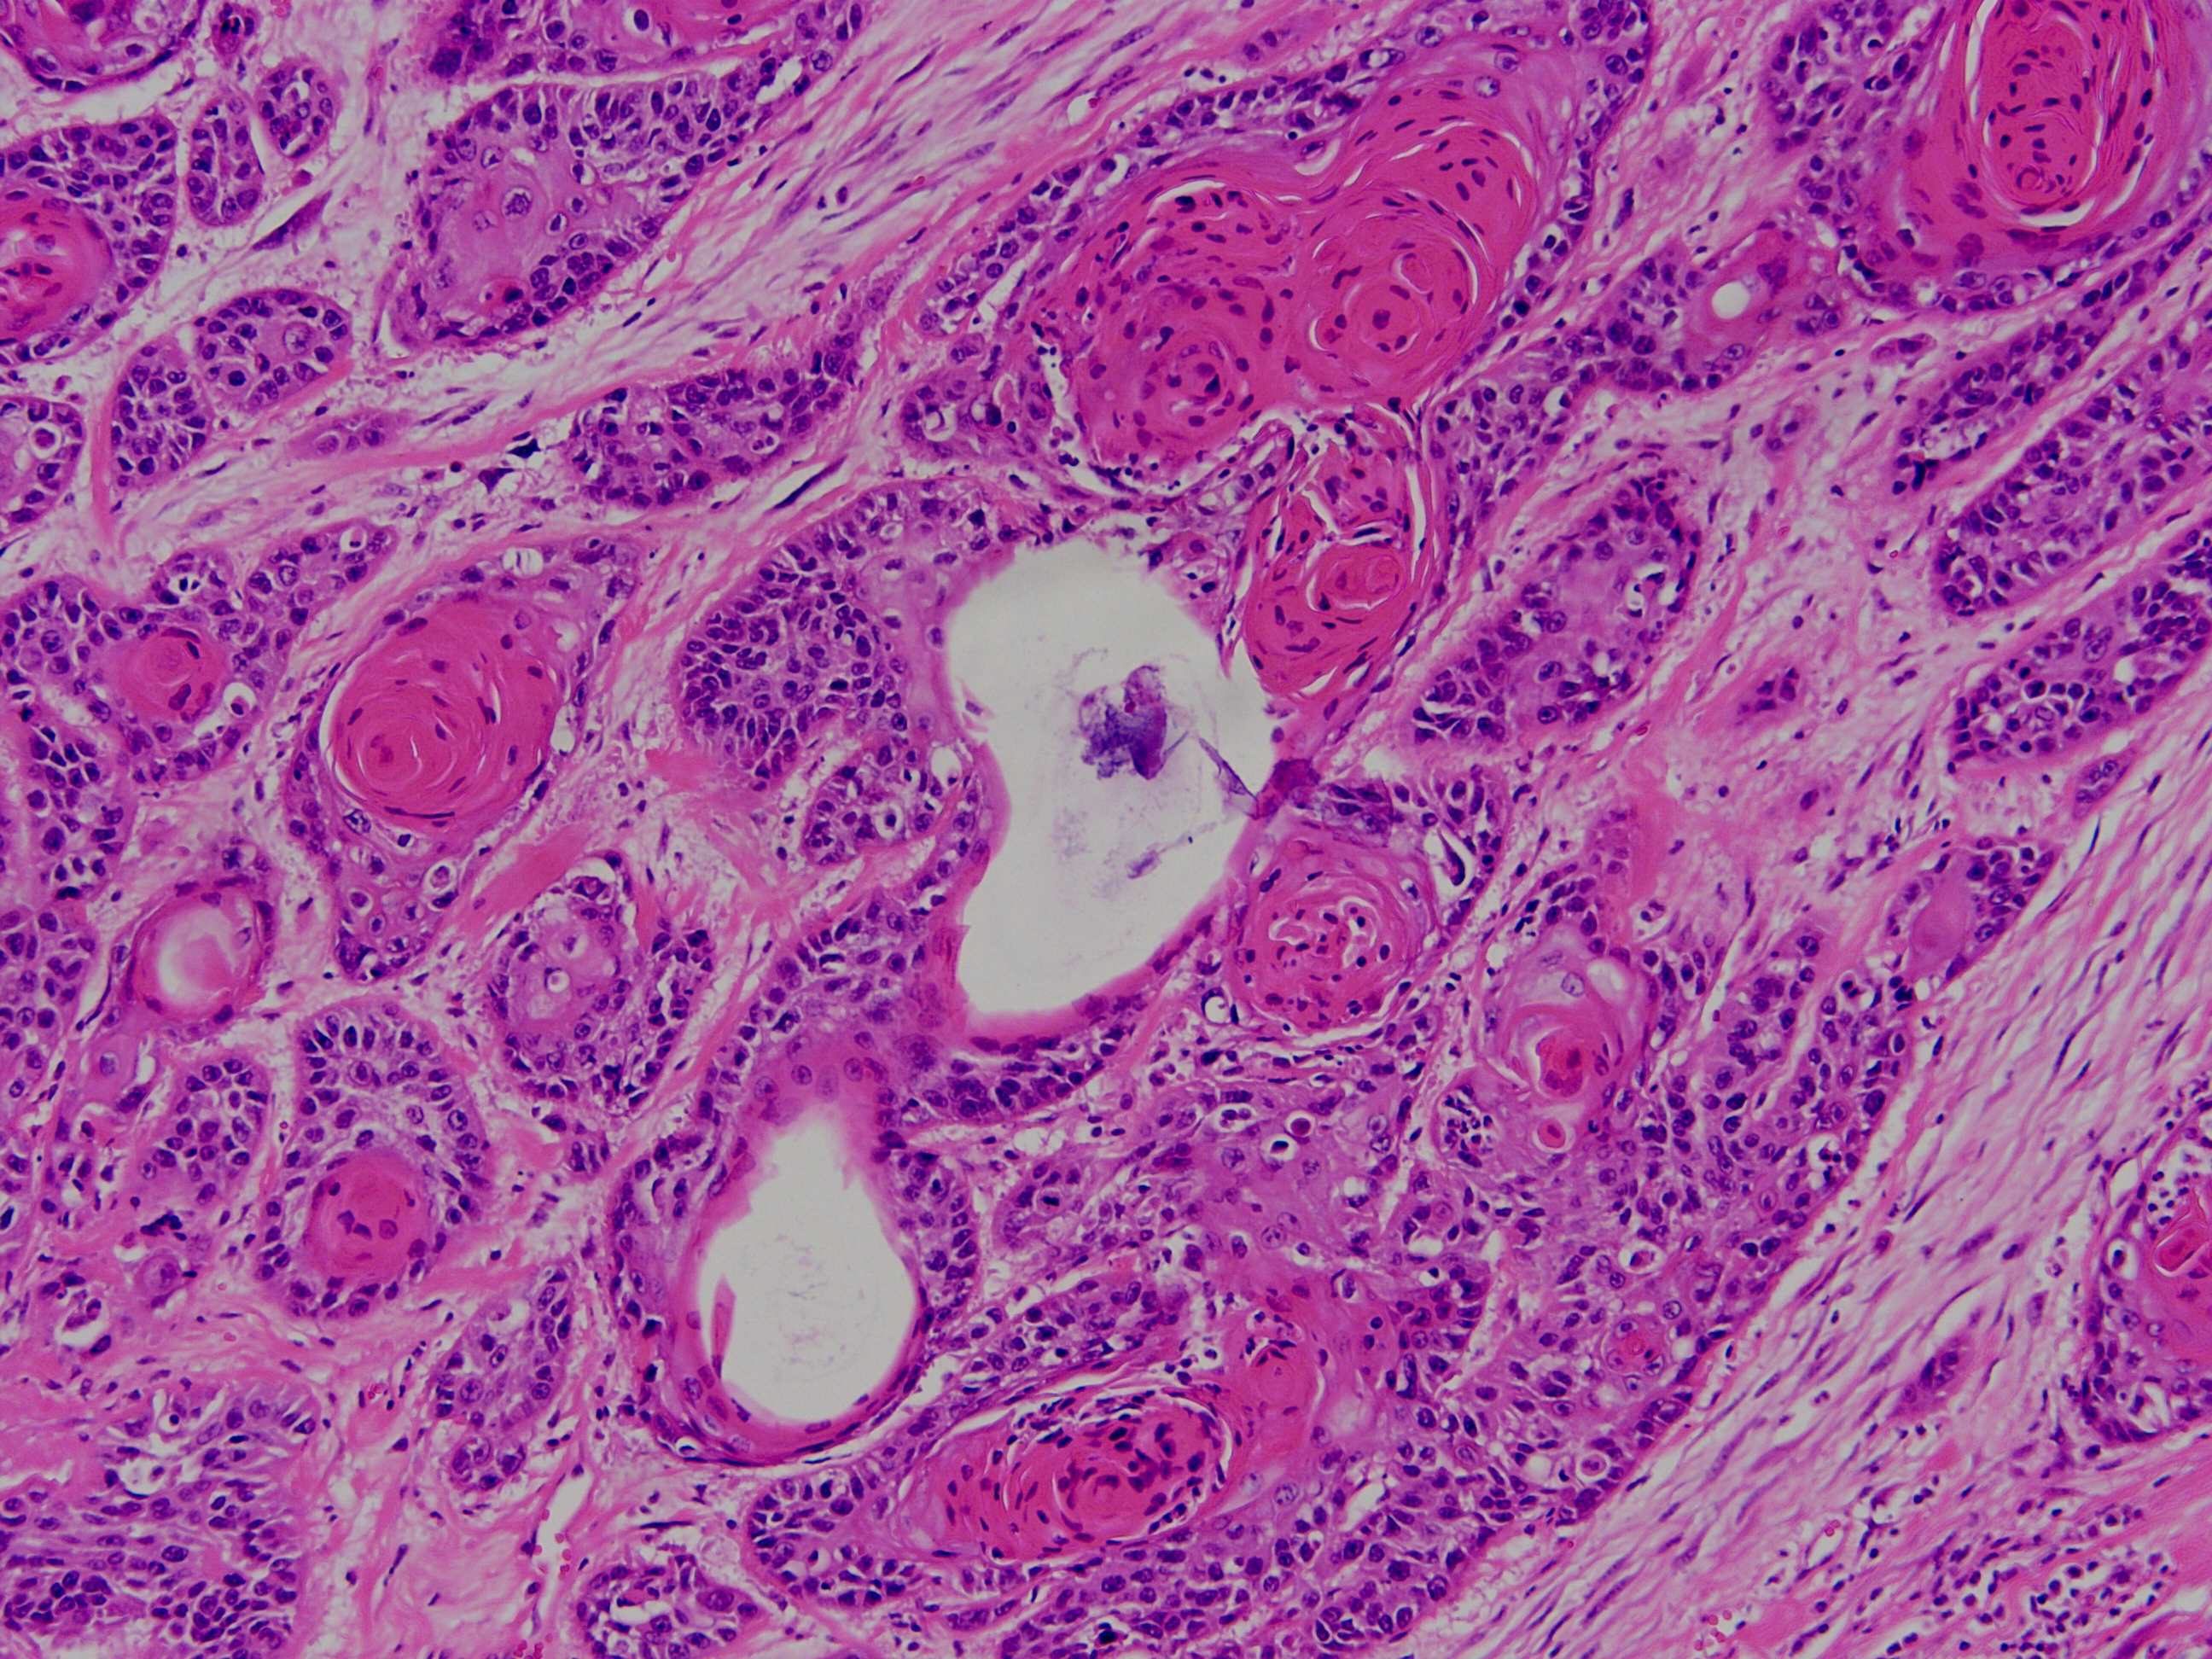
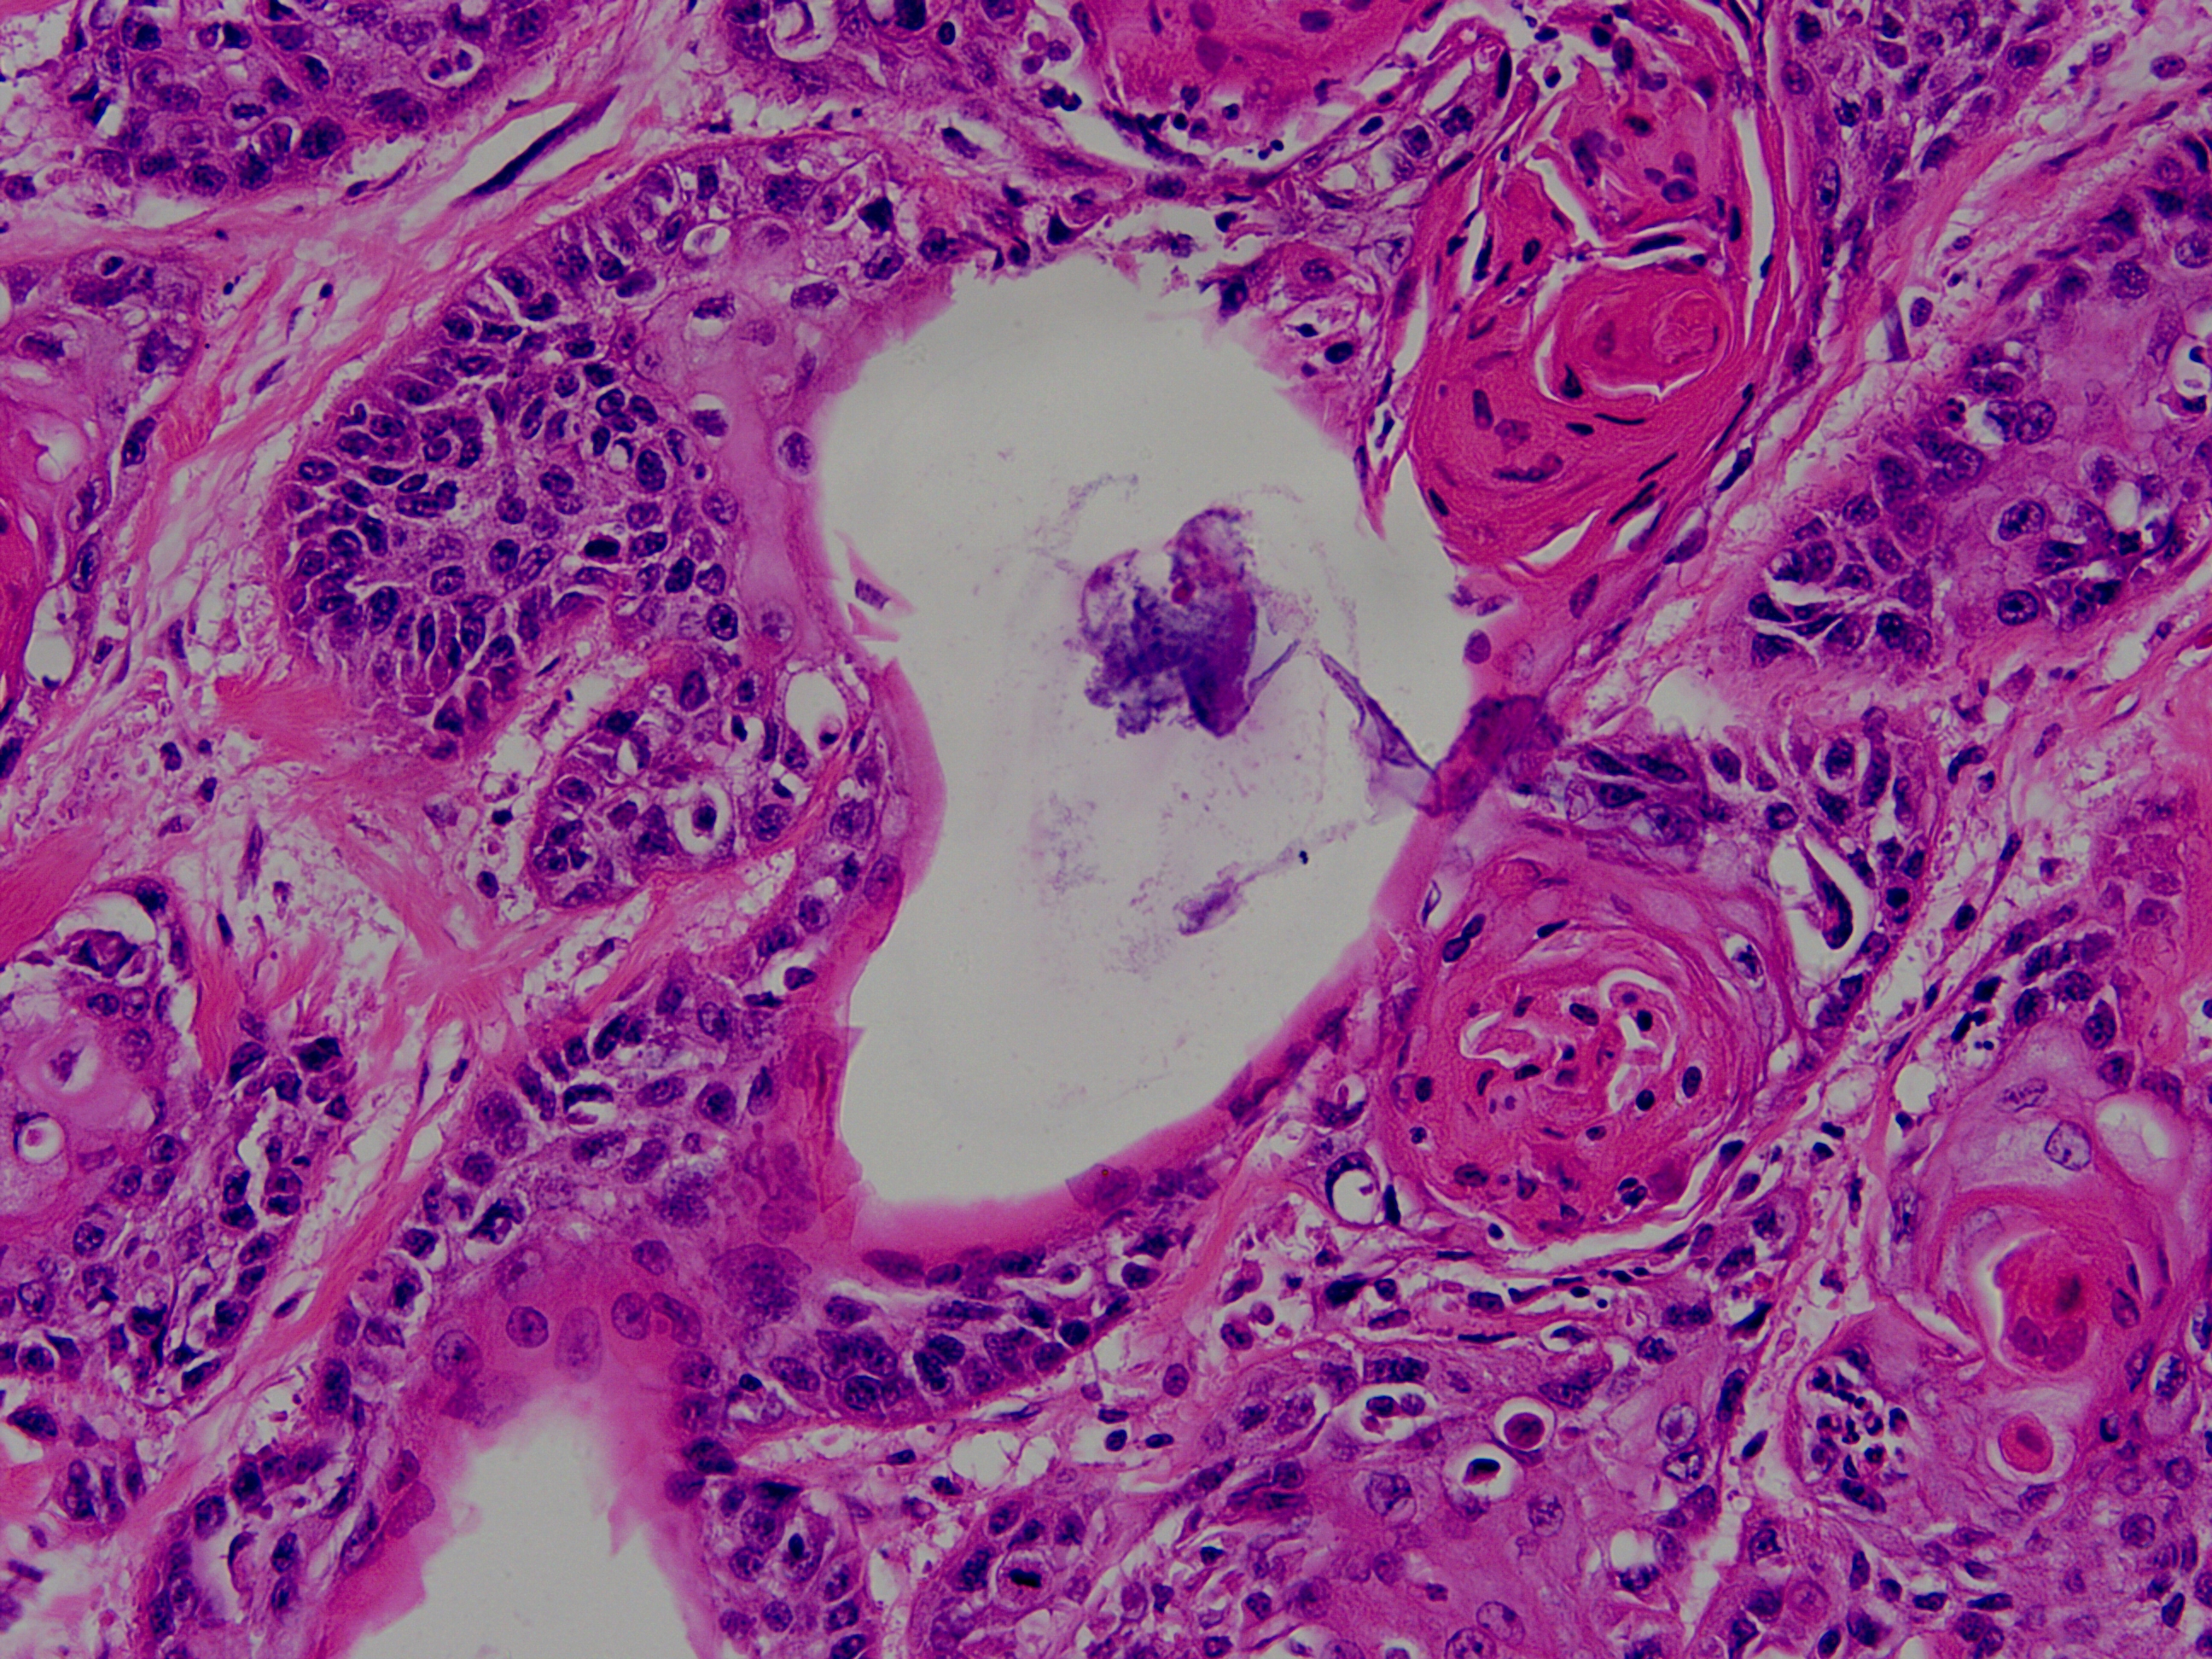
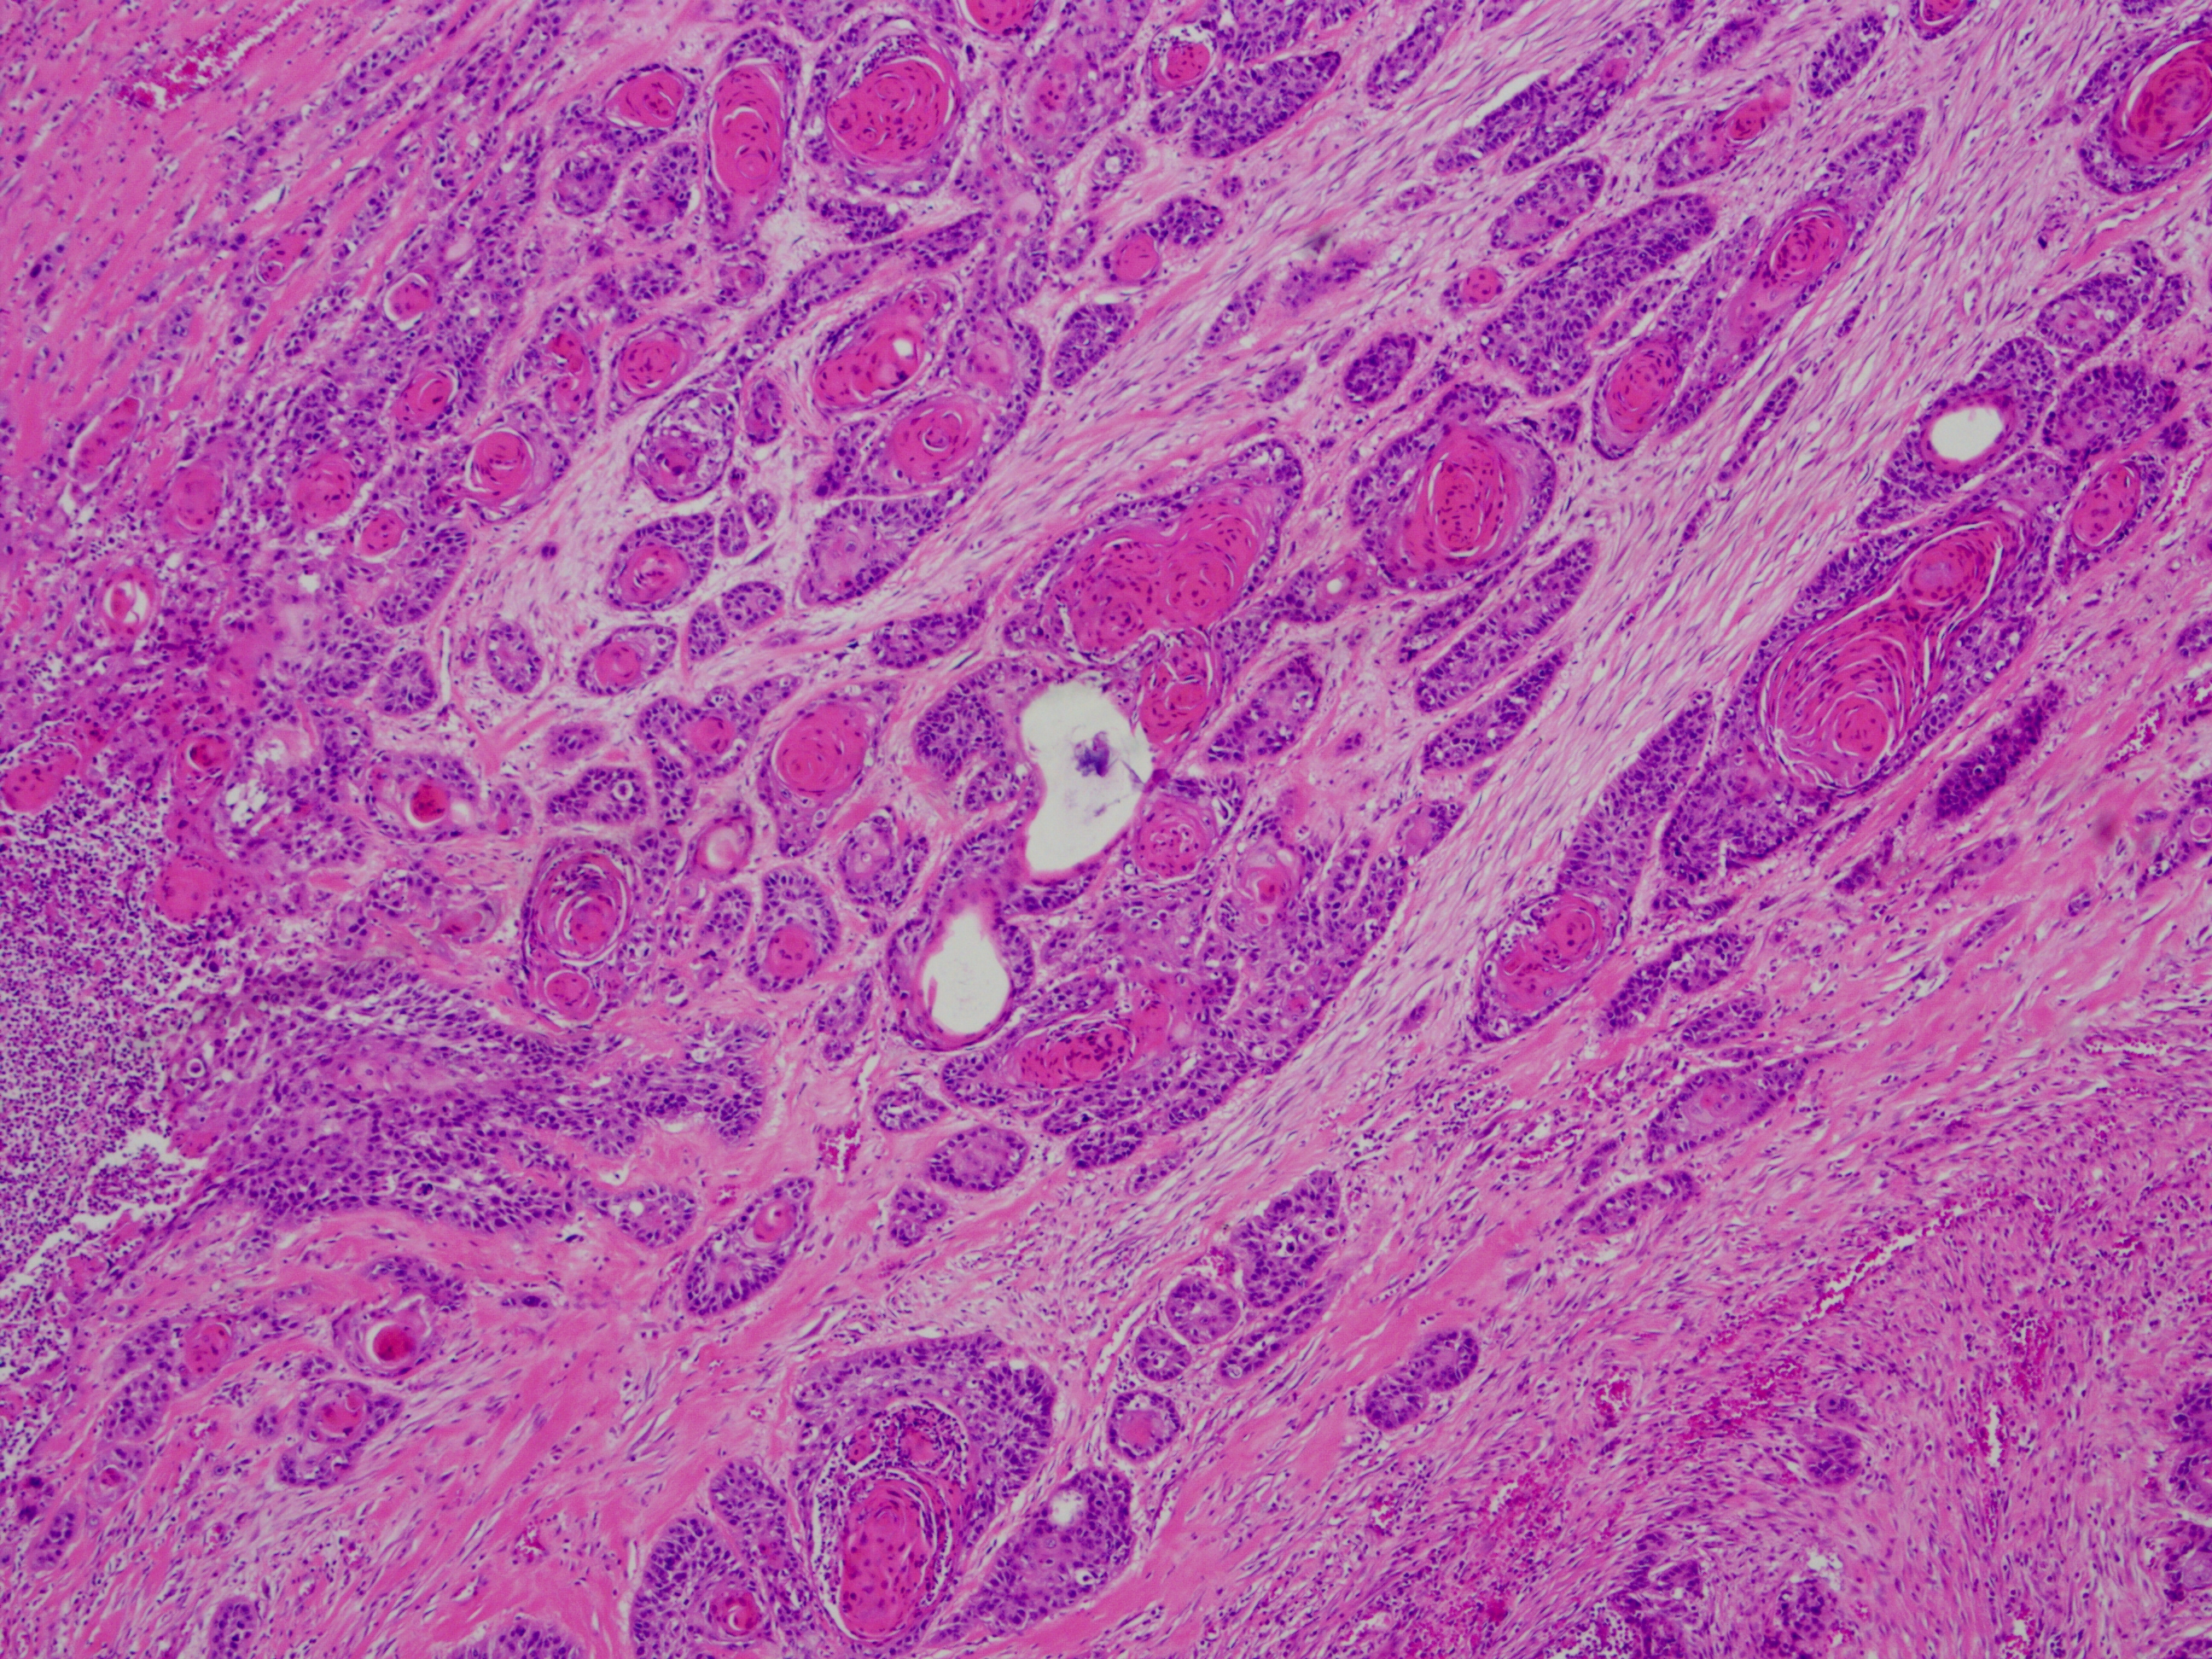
Light microscopy, hematoxylin and eosin stain, tissue from the tongue. In view is the central part of the tumor at ×100, ×200 and ×40, in that order.
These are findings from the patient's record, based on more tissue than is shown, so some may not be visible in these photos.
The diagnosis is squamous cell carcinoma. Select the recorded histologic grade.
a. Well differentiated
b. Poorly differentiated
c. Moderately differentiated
Moderately differentiated (option c).
The record does not list perineural invasion (PNI), vascular invasion or lymph node metastasis. The record gives the resection margin as clear of tumor.